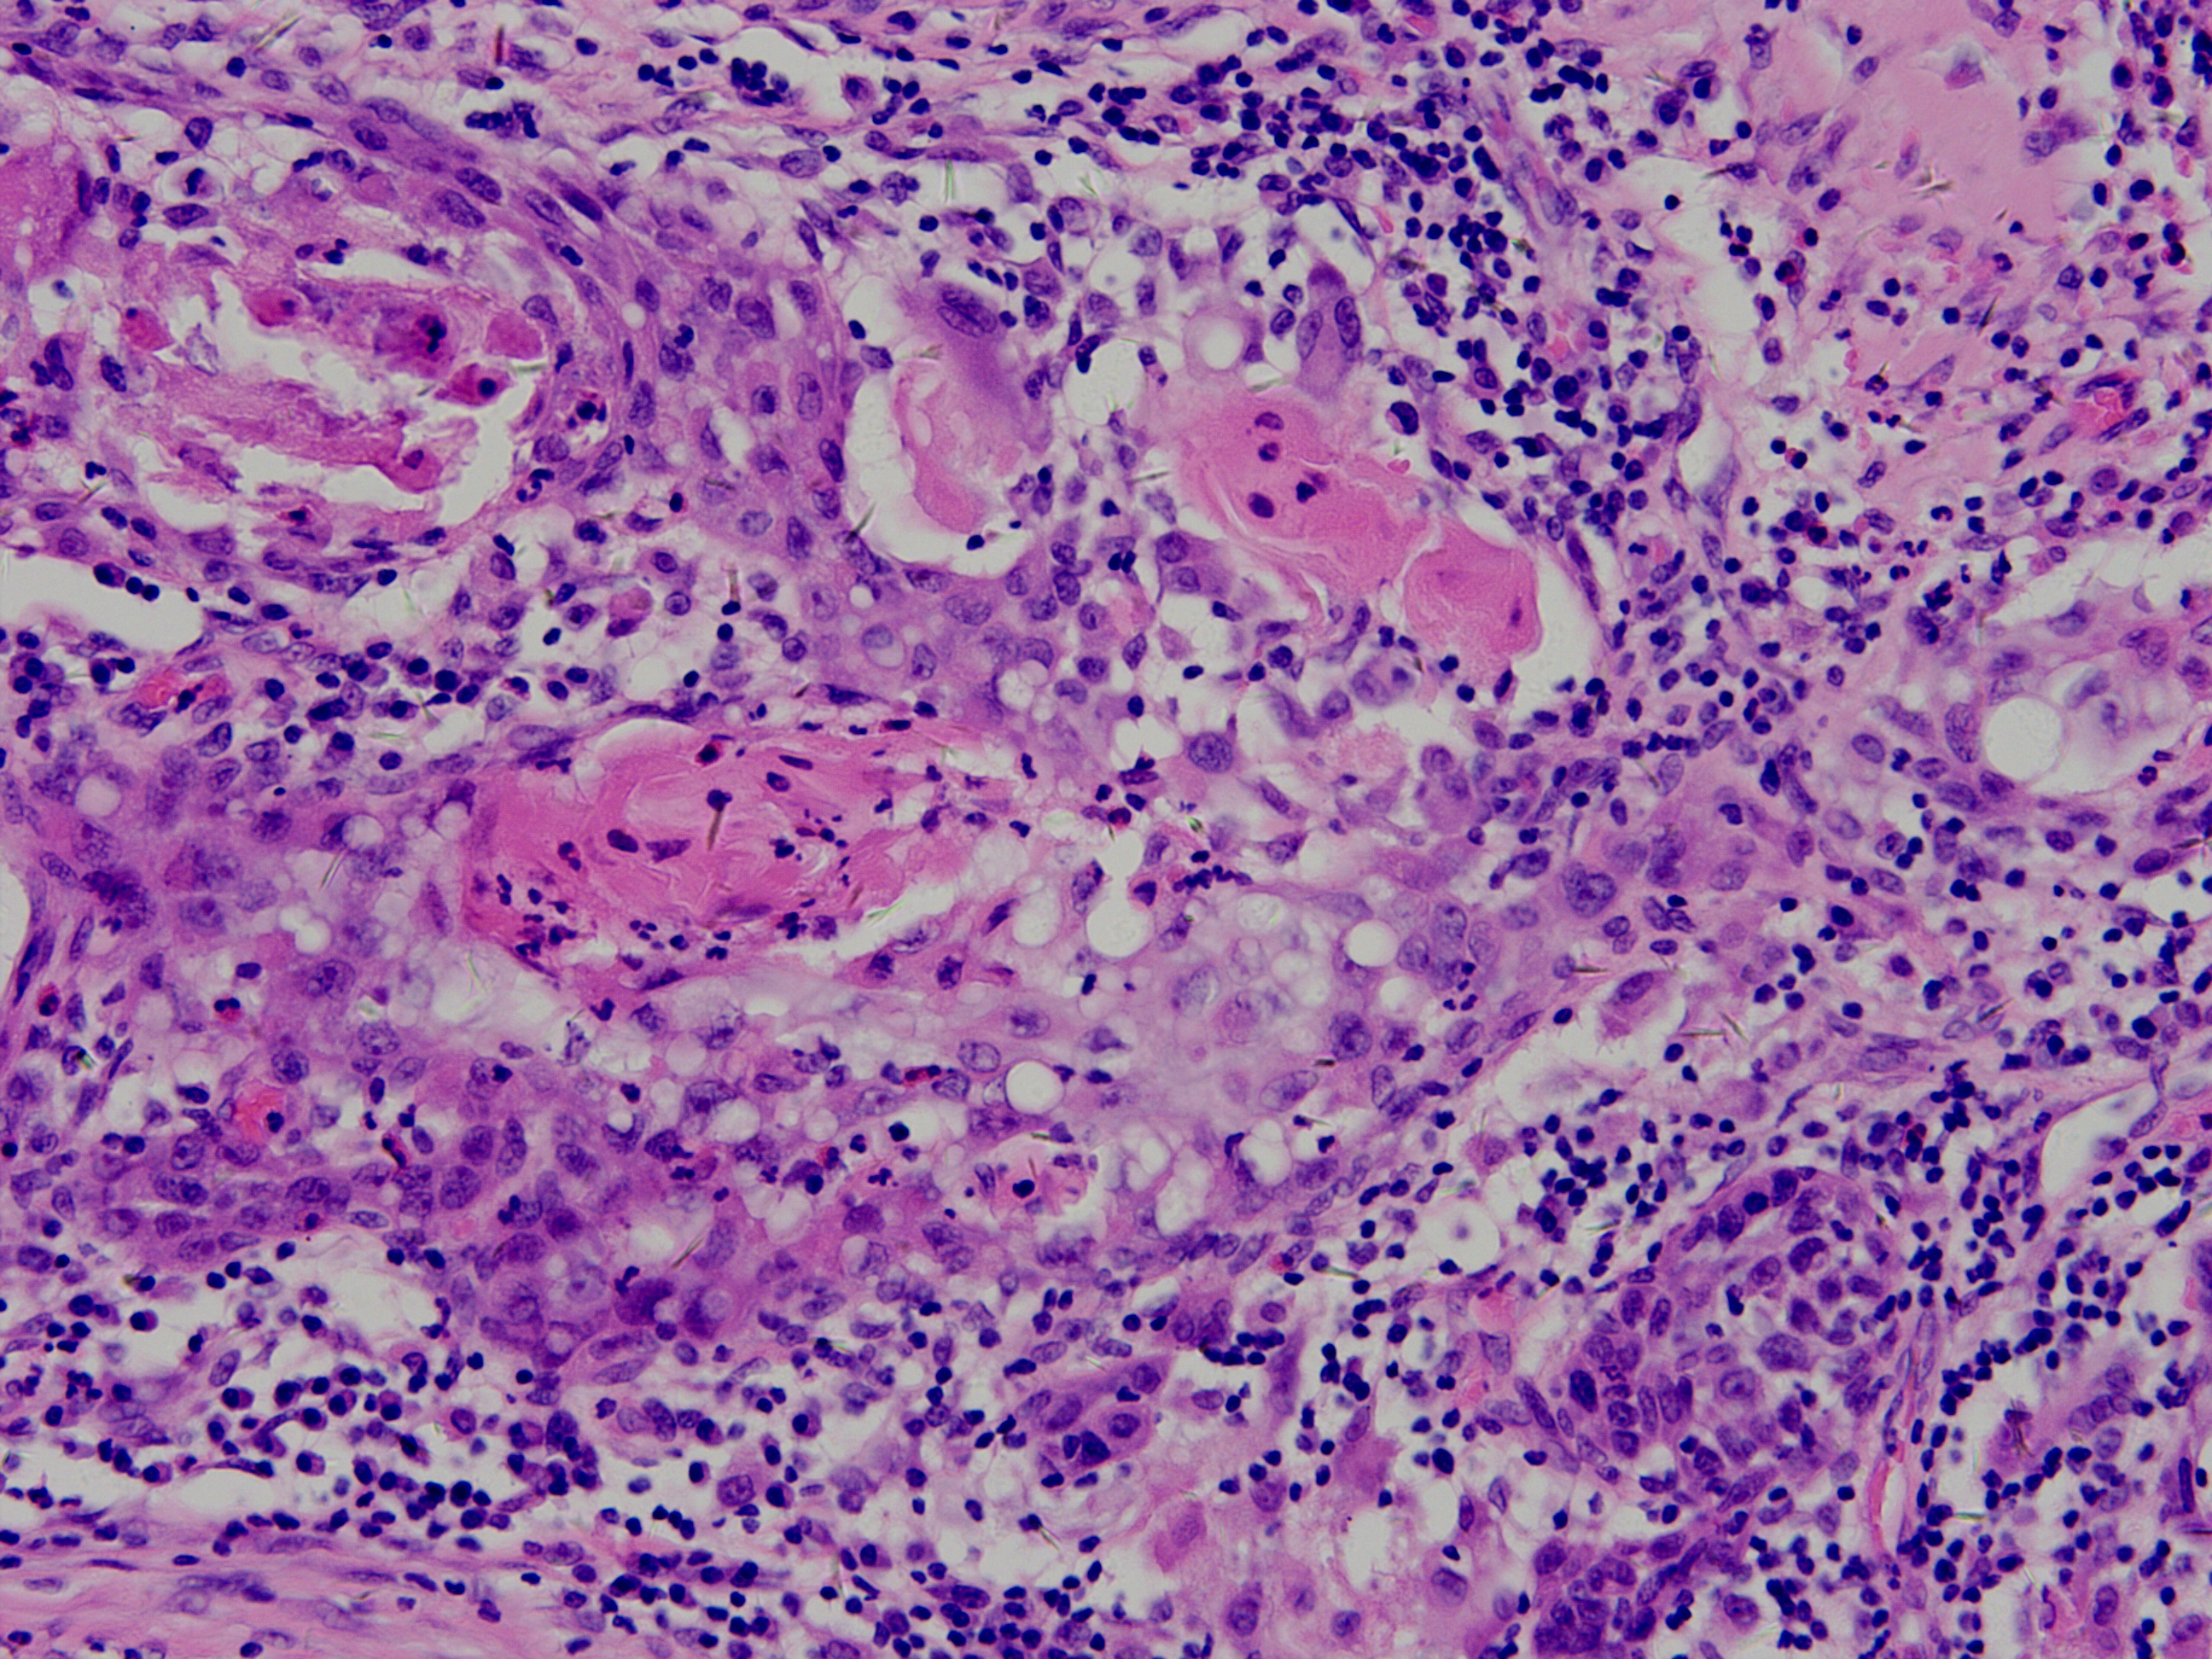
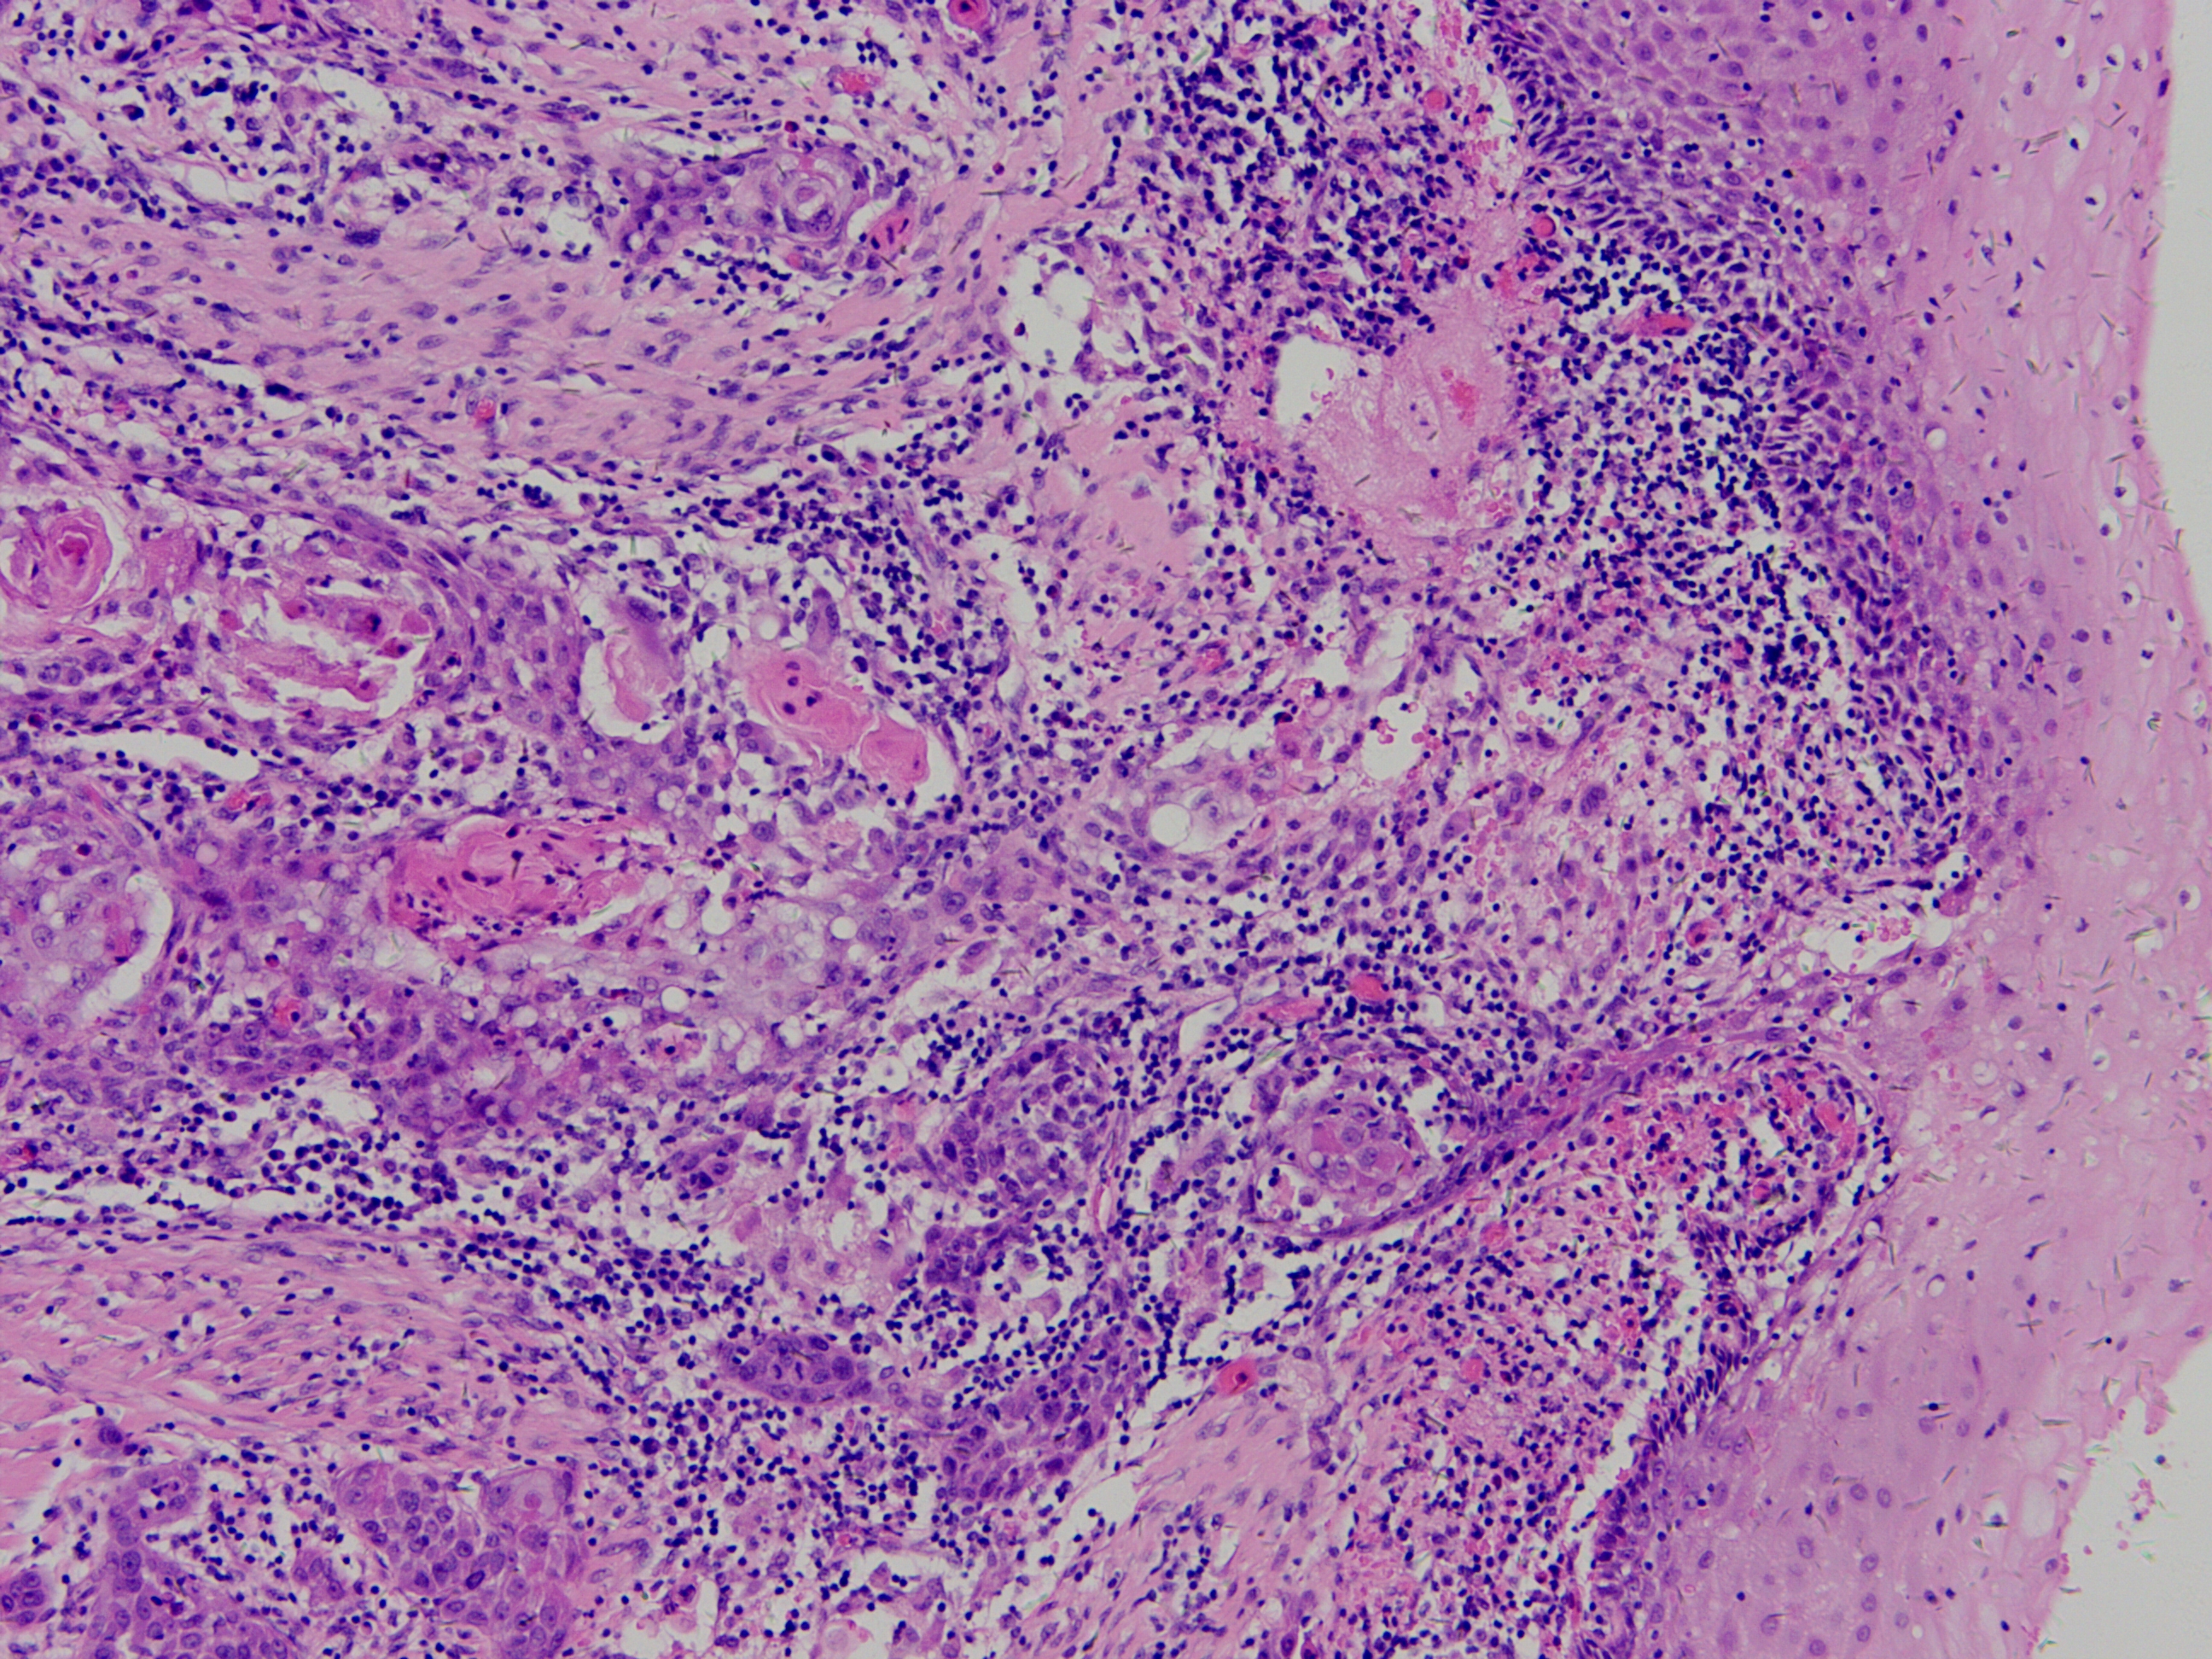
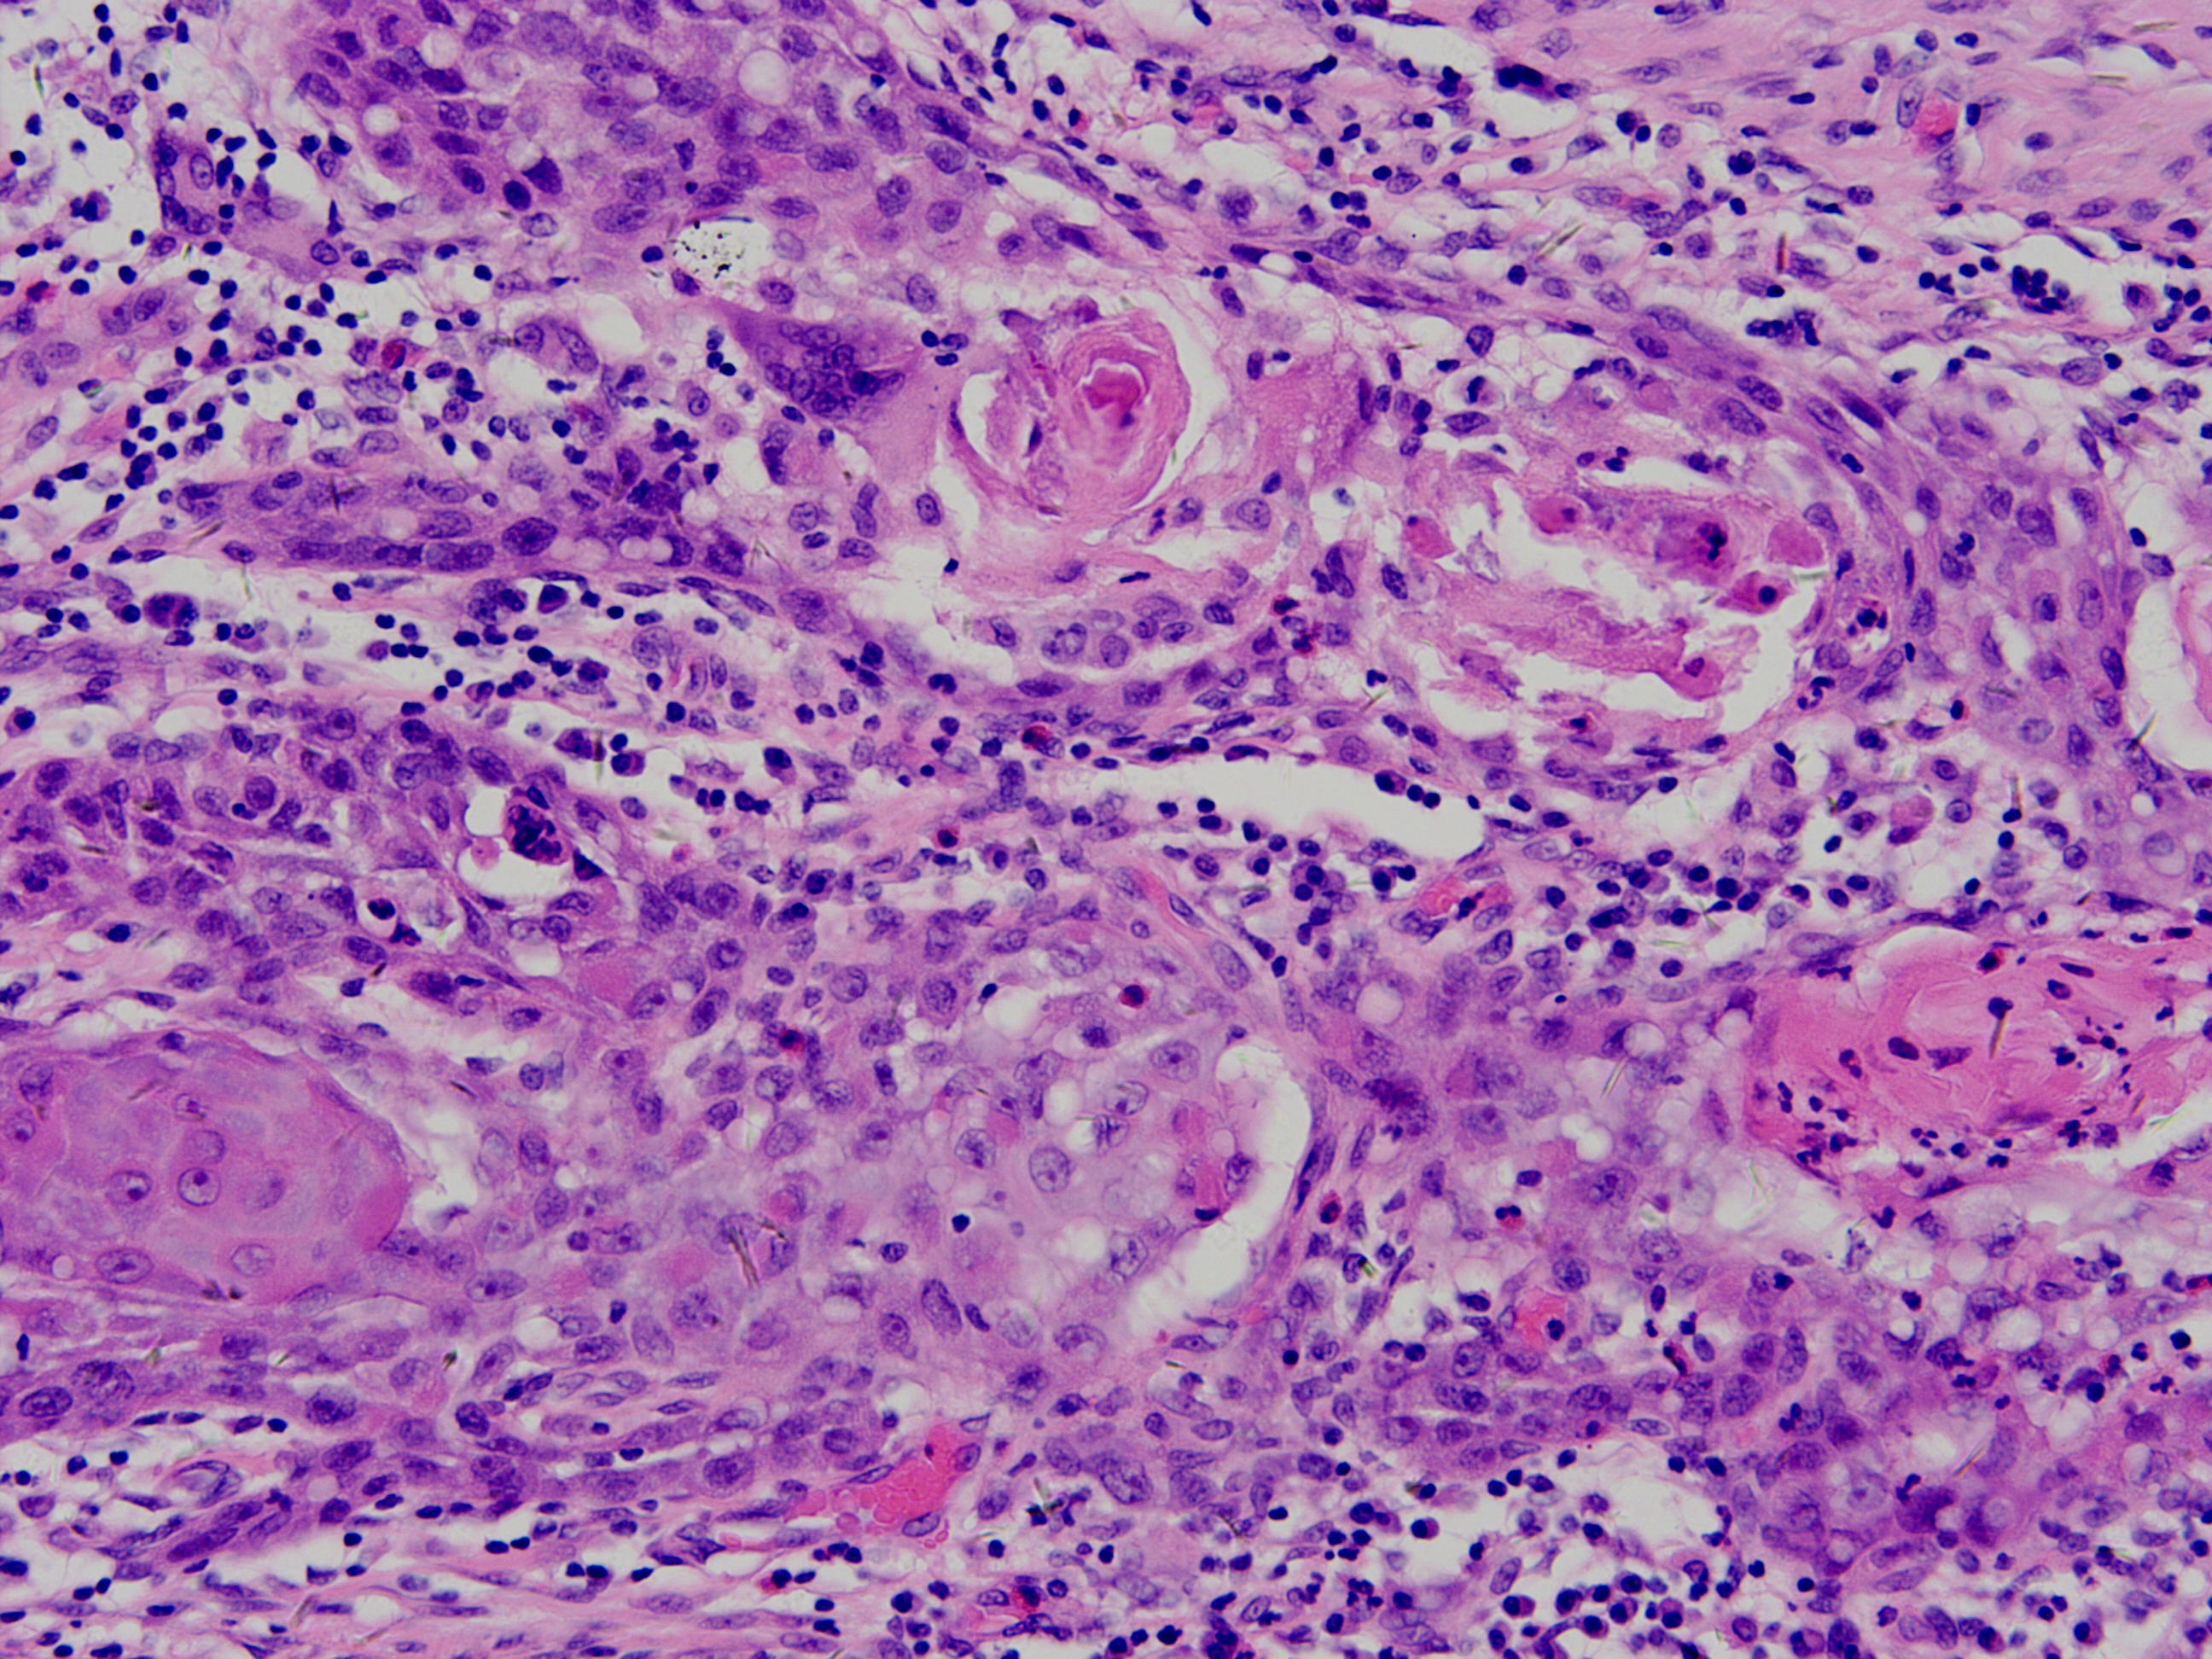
Formalin-fixed, paraffin-embedded tissue from the tongue, stained with H&E; three microscope photos from the lesion.
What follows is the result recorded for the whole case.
The tumor was diagnosed as moderately differentiated squamous cell carcinoma (G2).